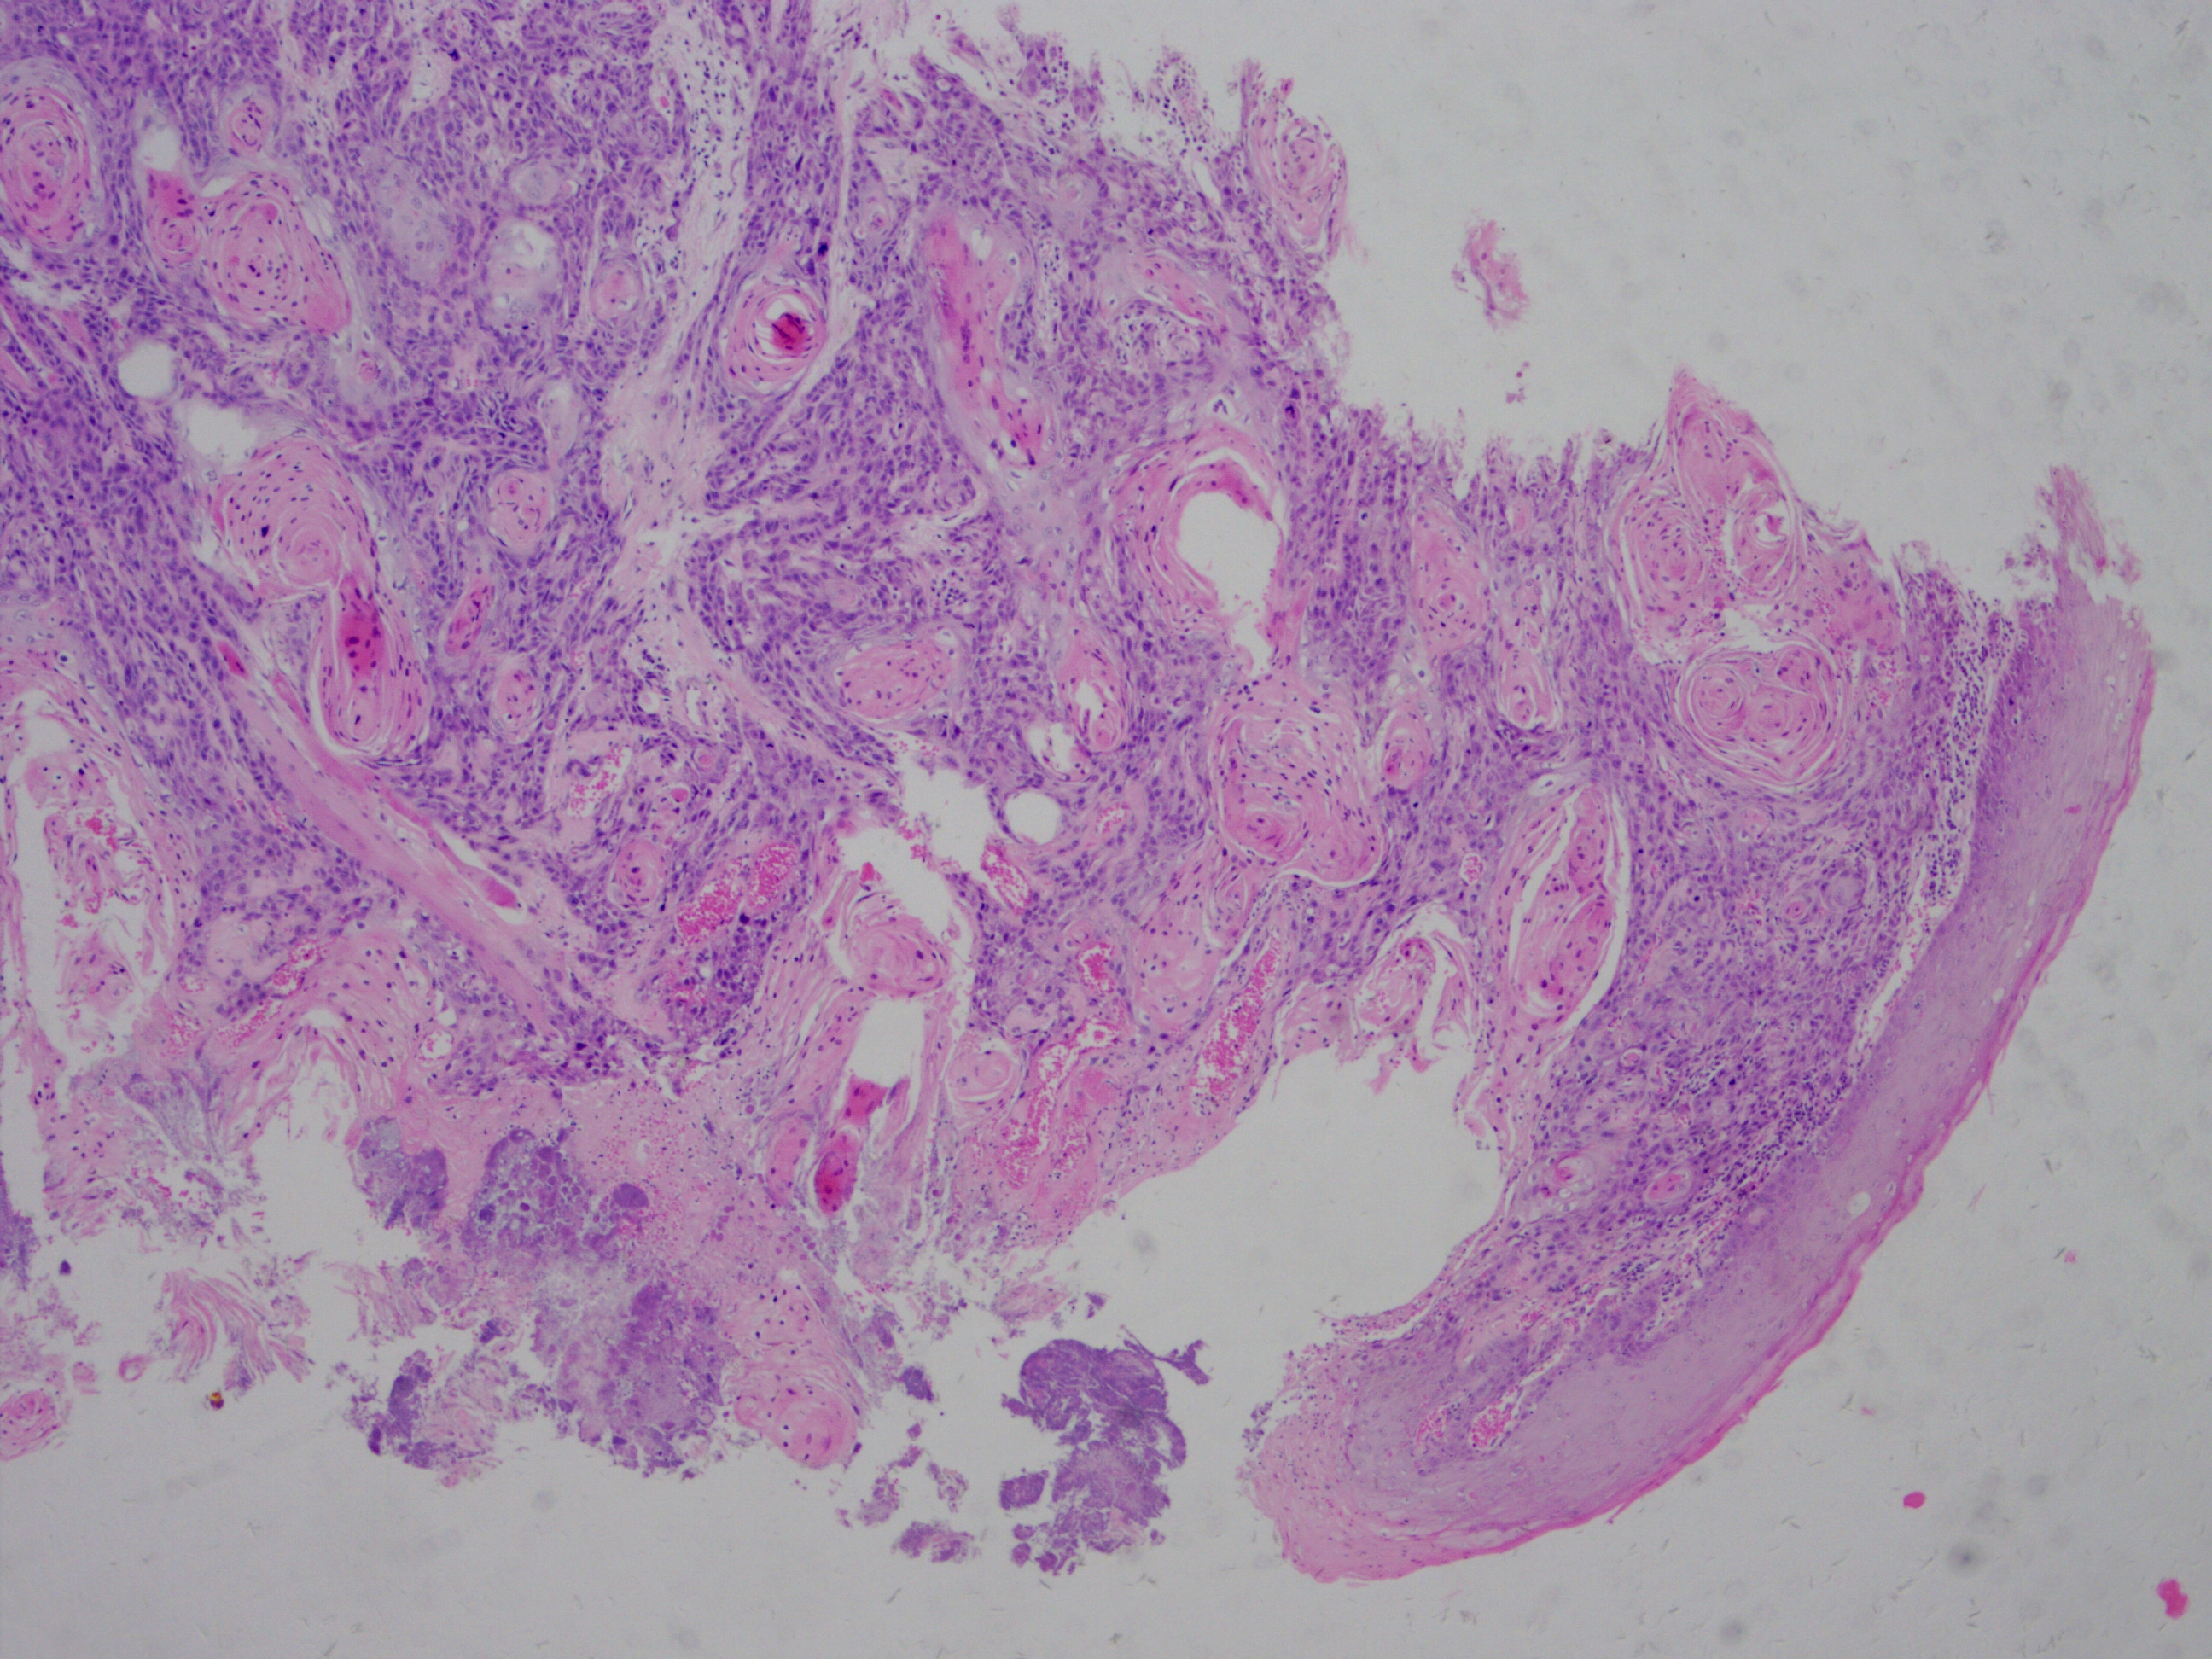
Image 1: H&E stain, 4x objective.
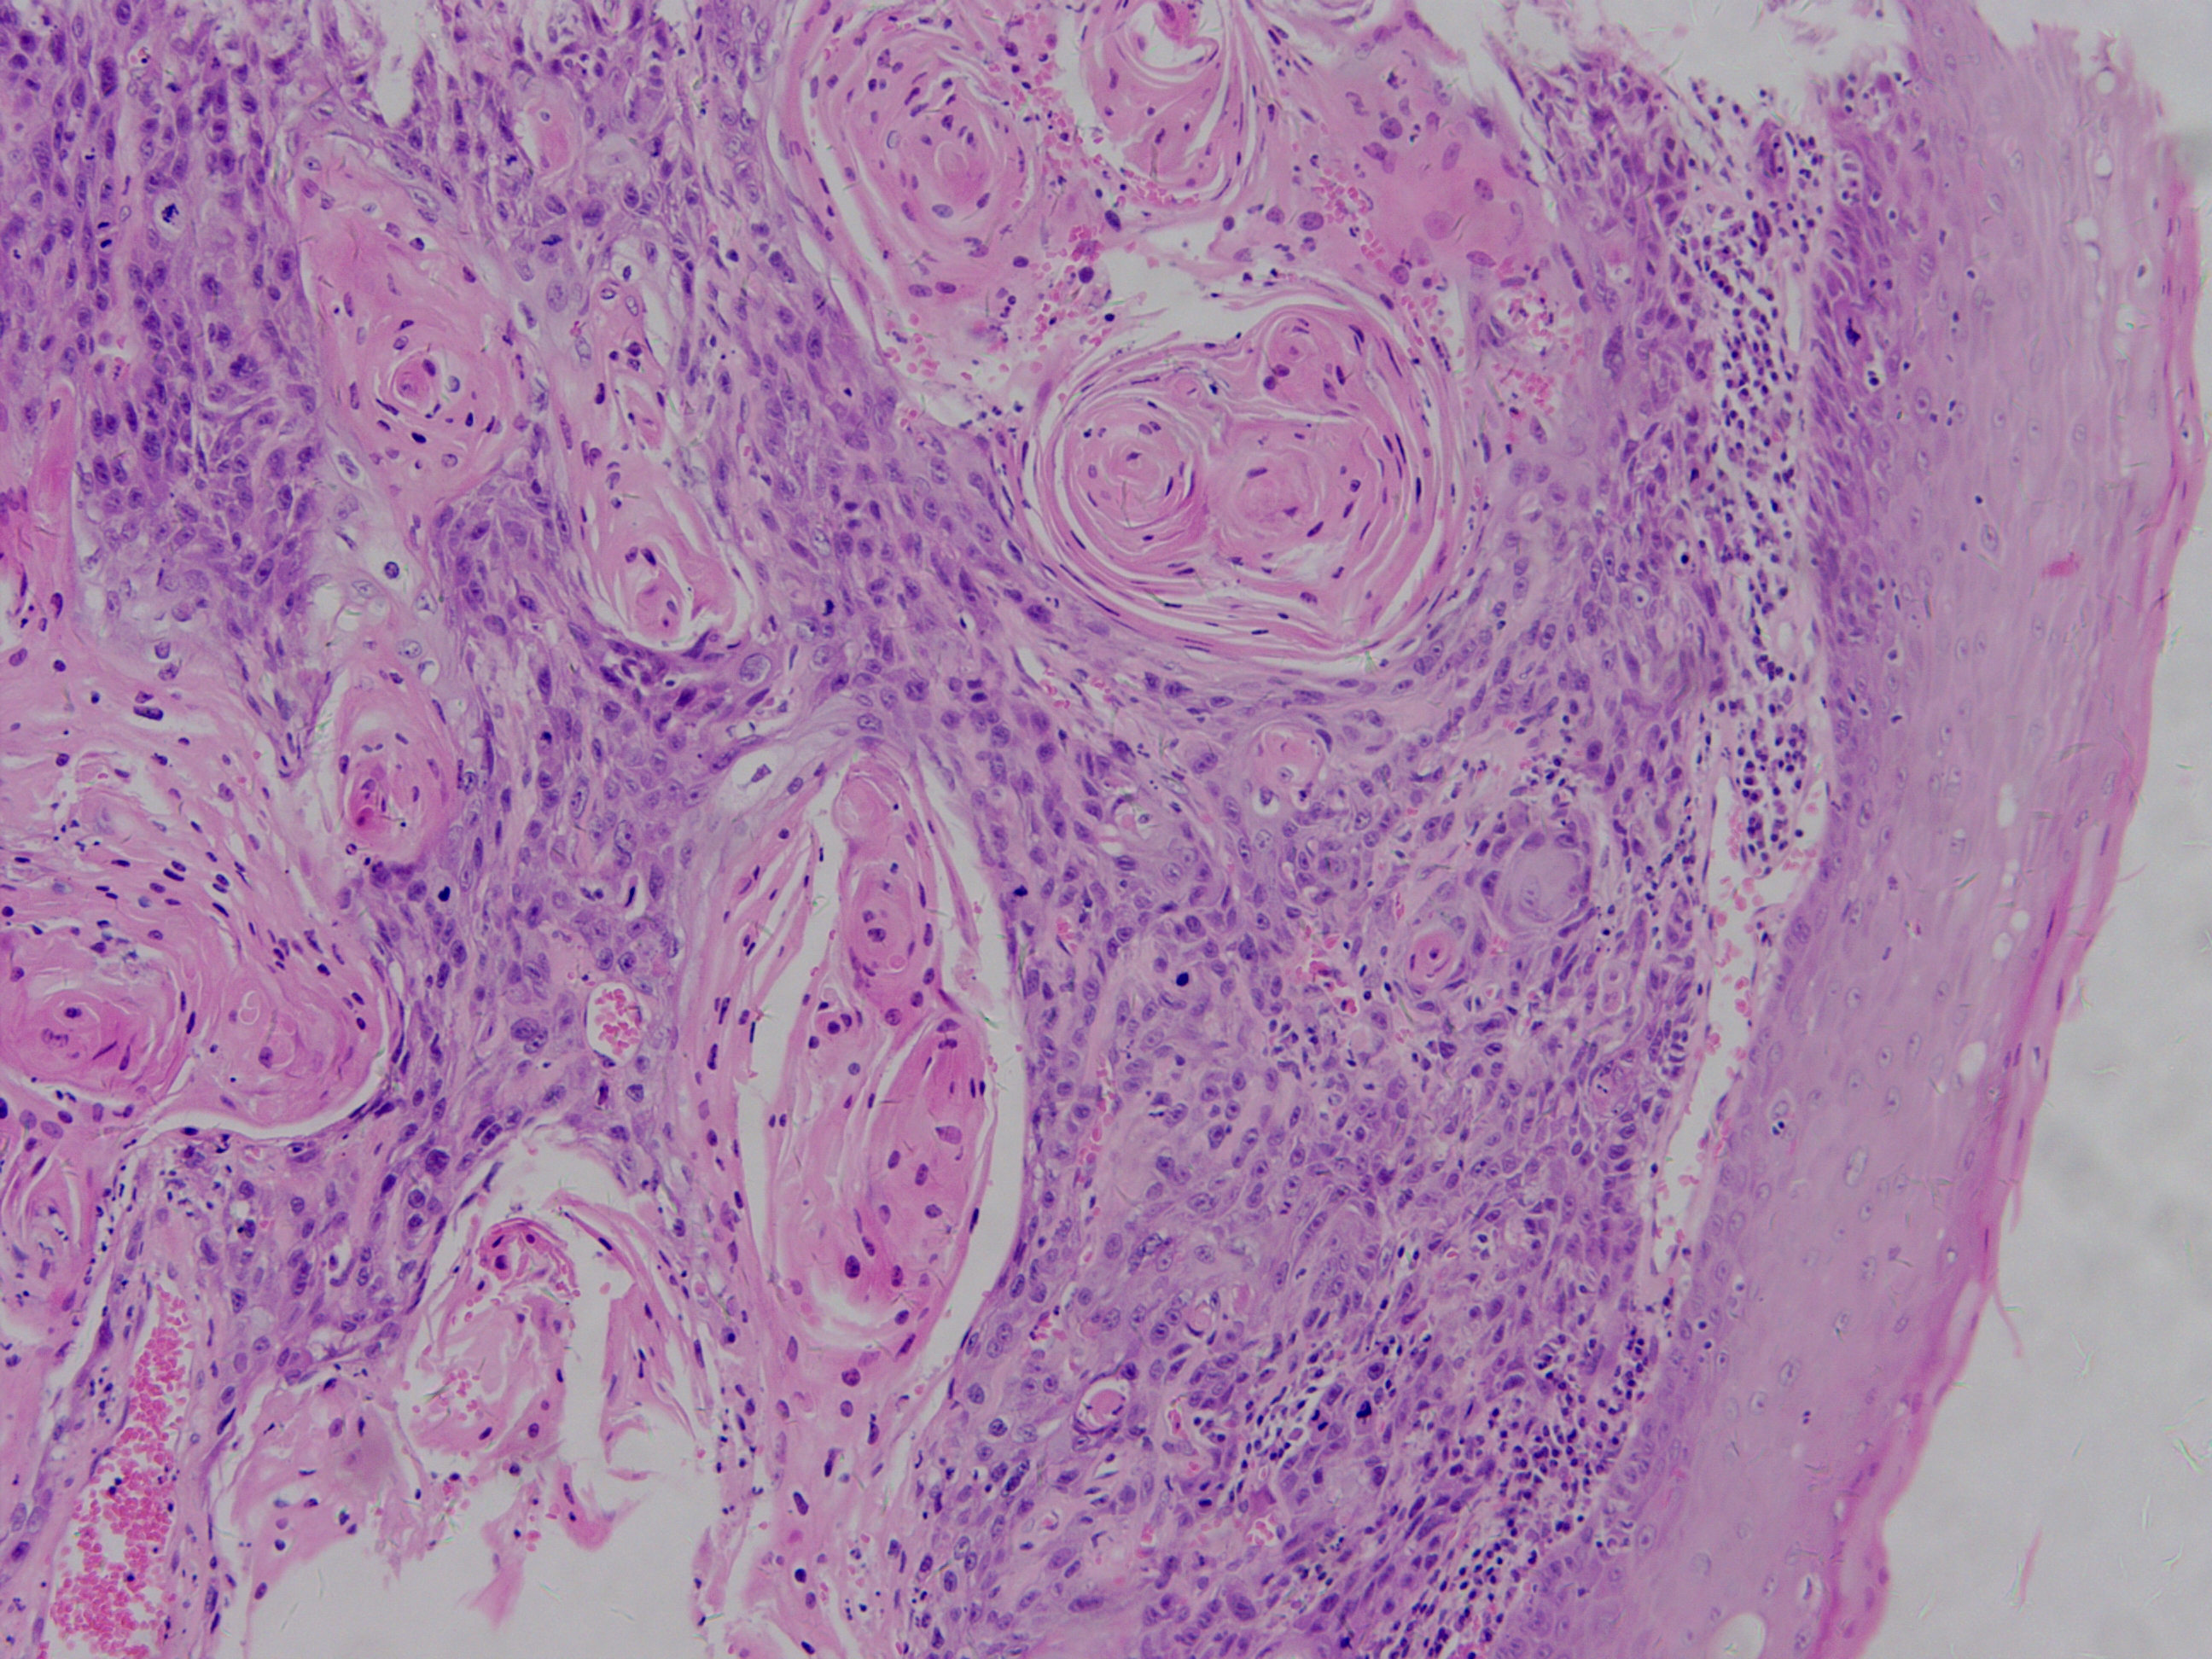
Image 2: H&E stain, 10x objective.
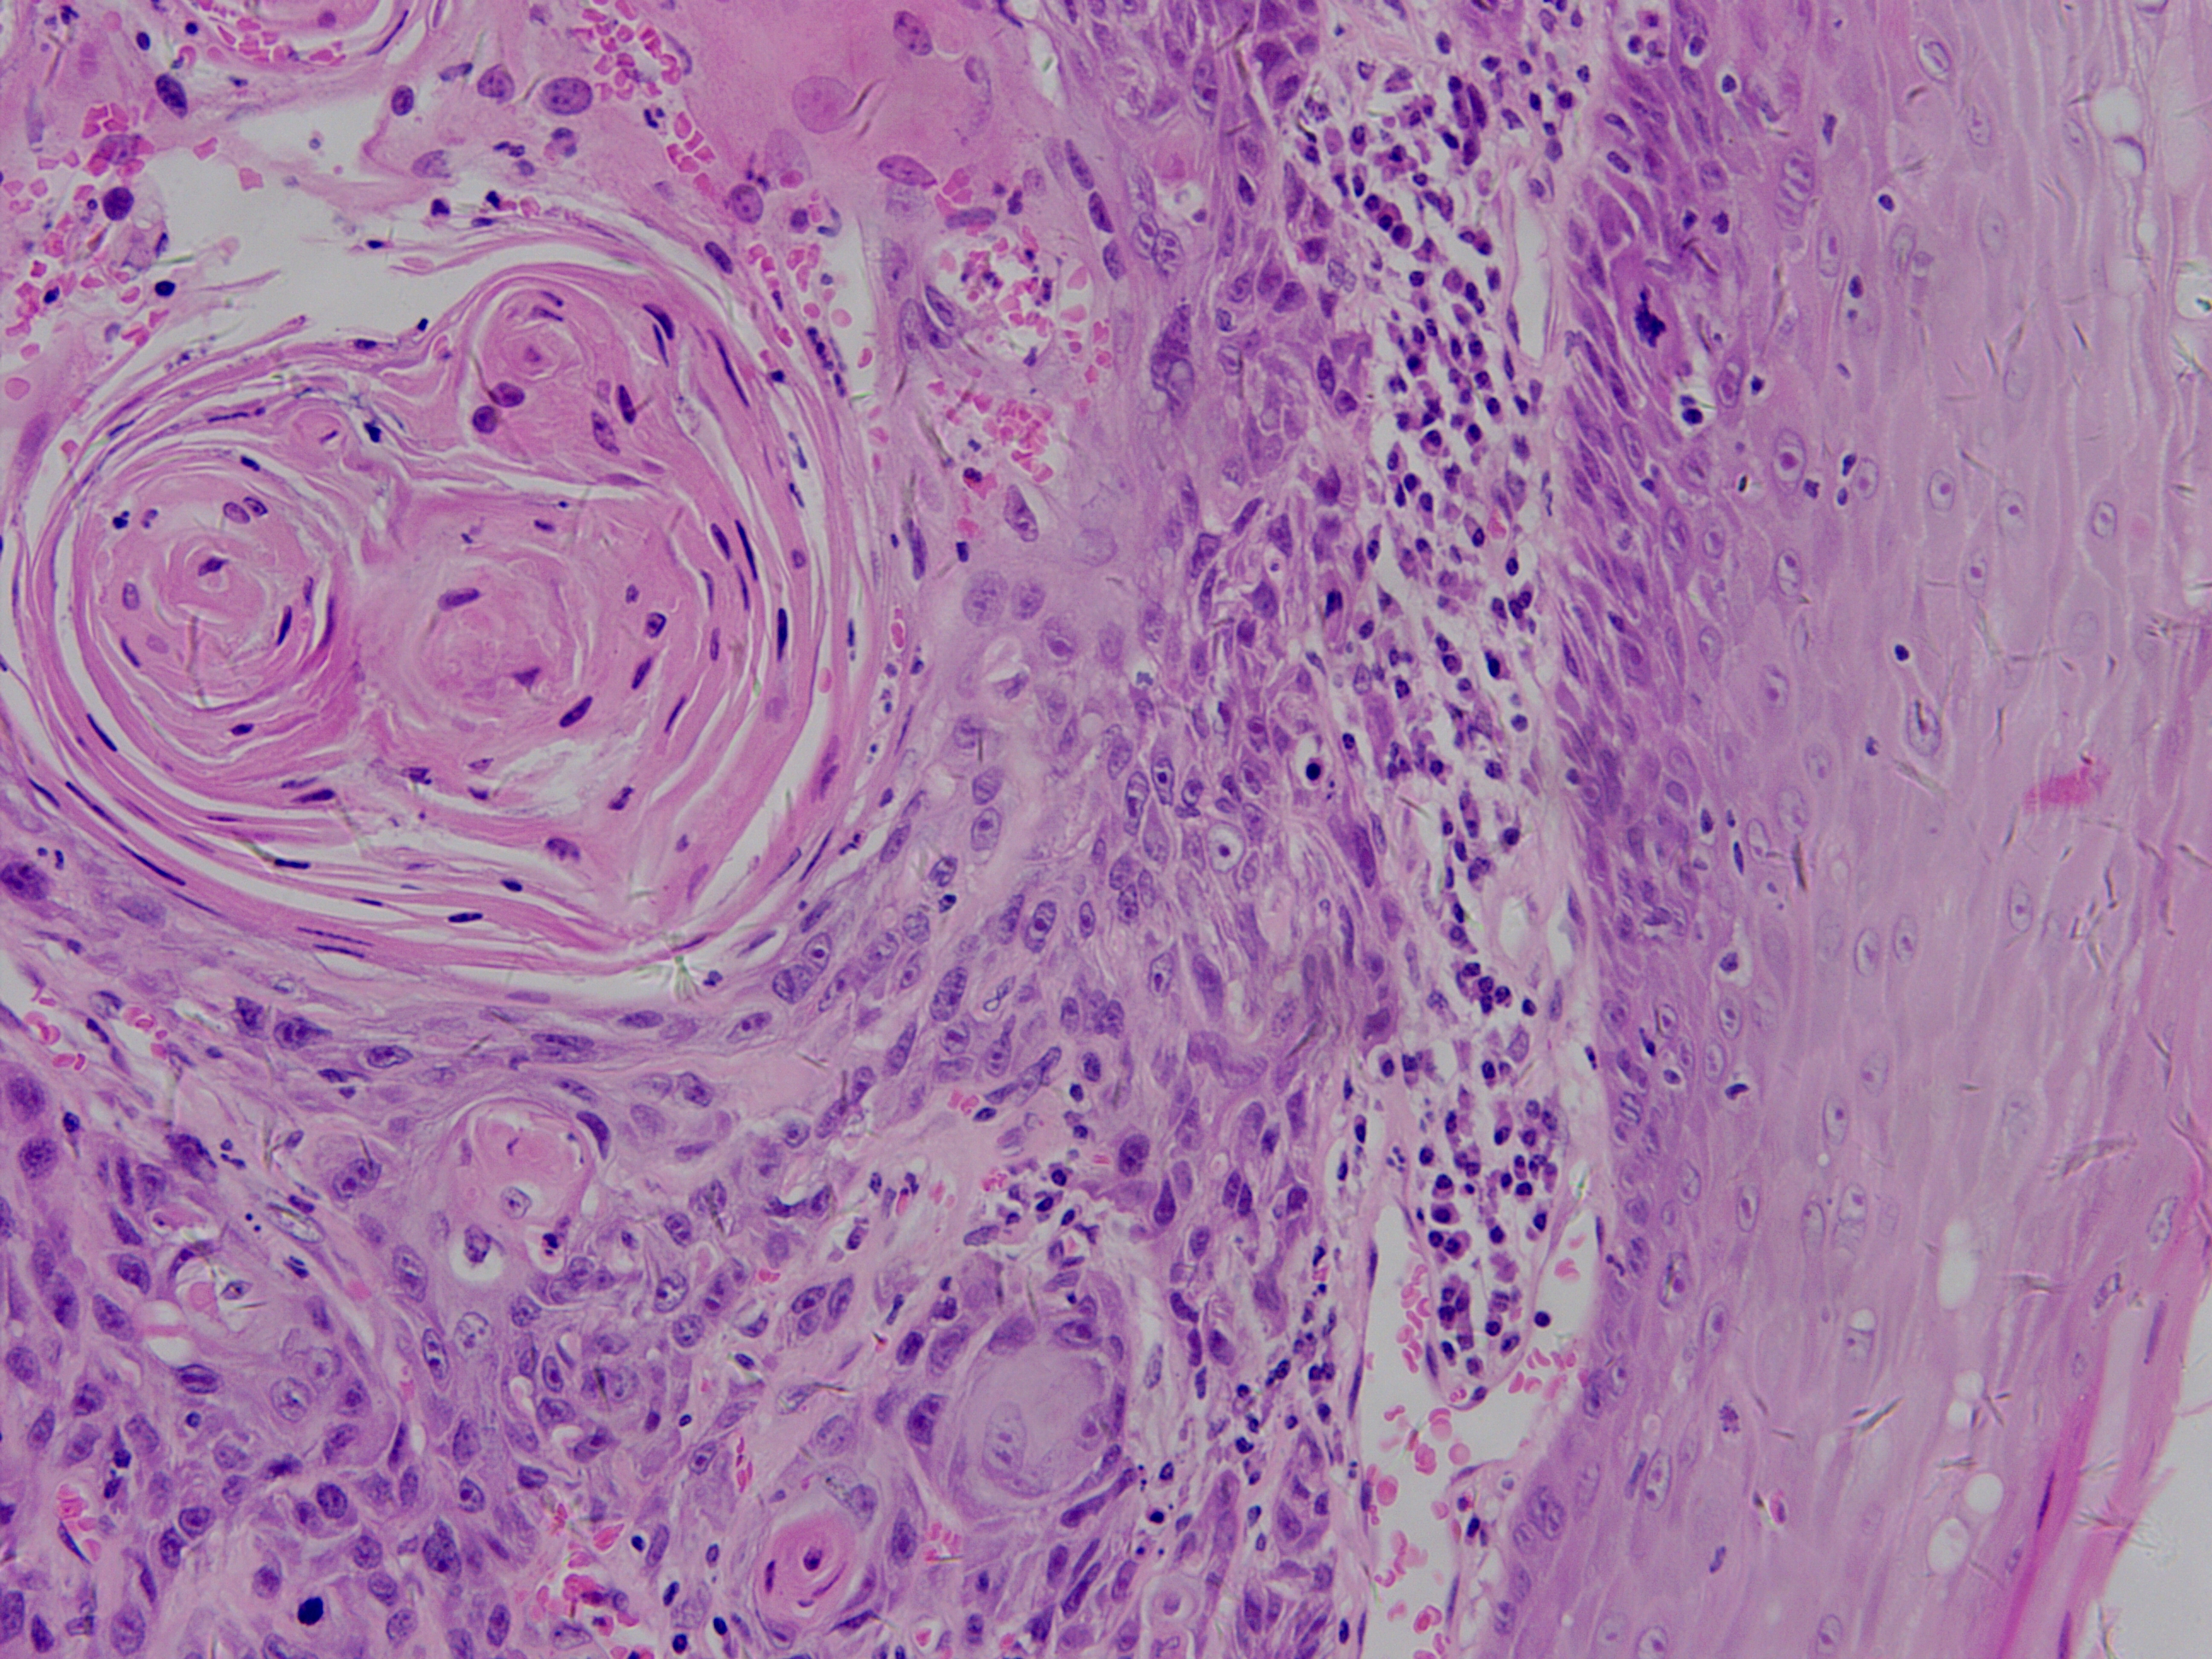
Image 3: H&E stain, 20x objective.
H&E section from the oral cavity or oropharynx showing the tumor.
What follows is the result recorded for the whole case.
The tumor was diagnosed as well differentiated squamous cell carcinoma (G1).